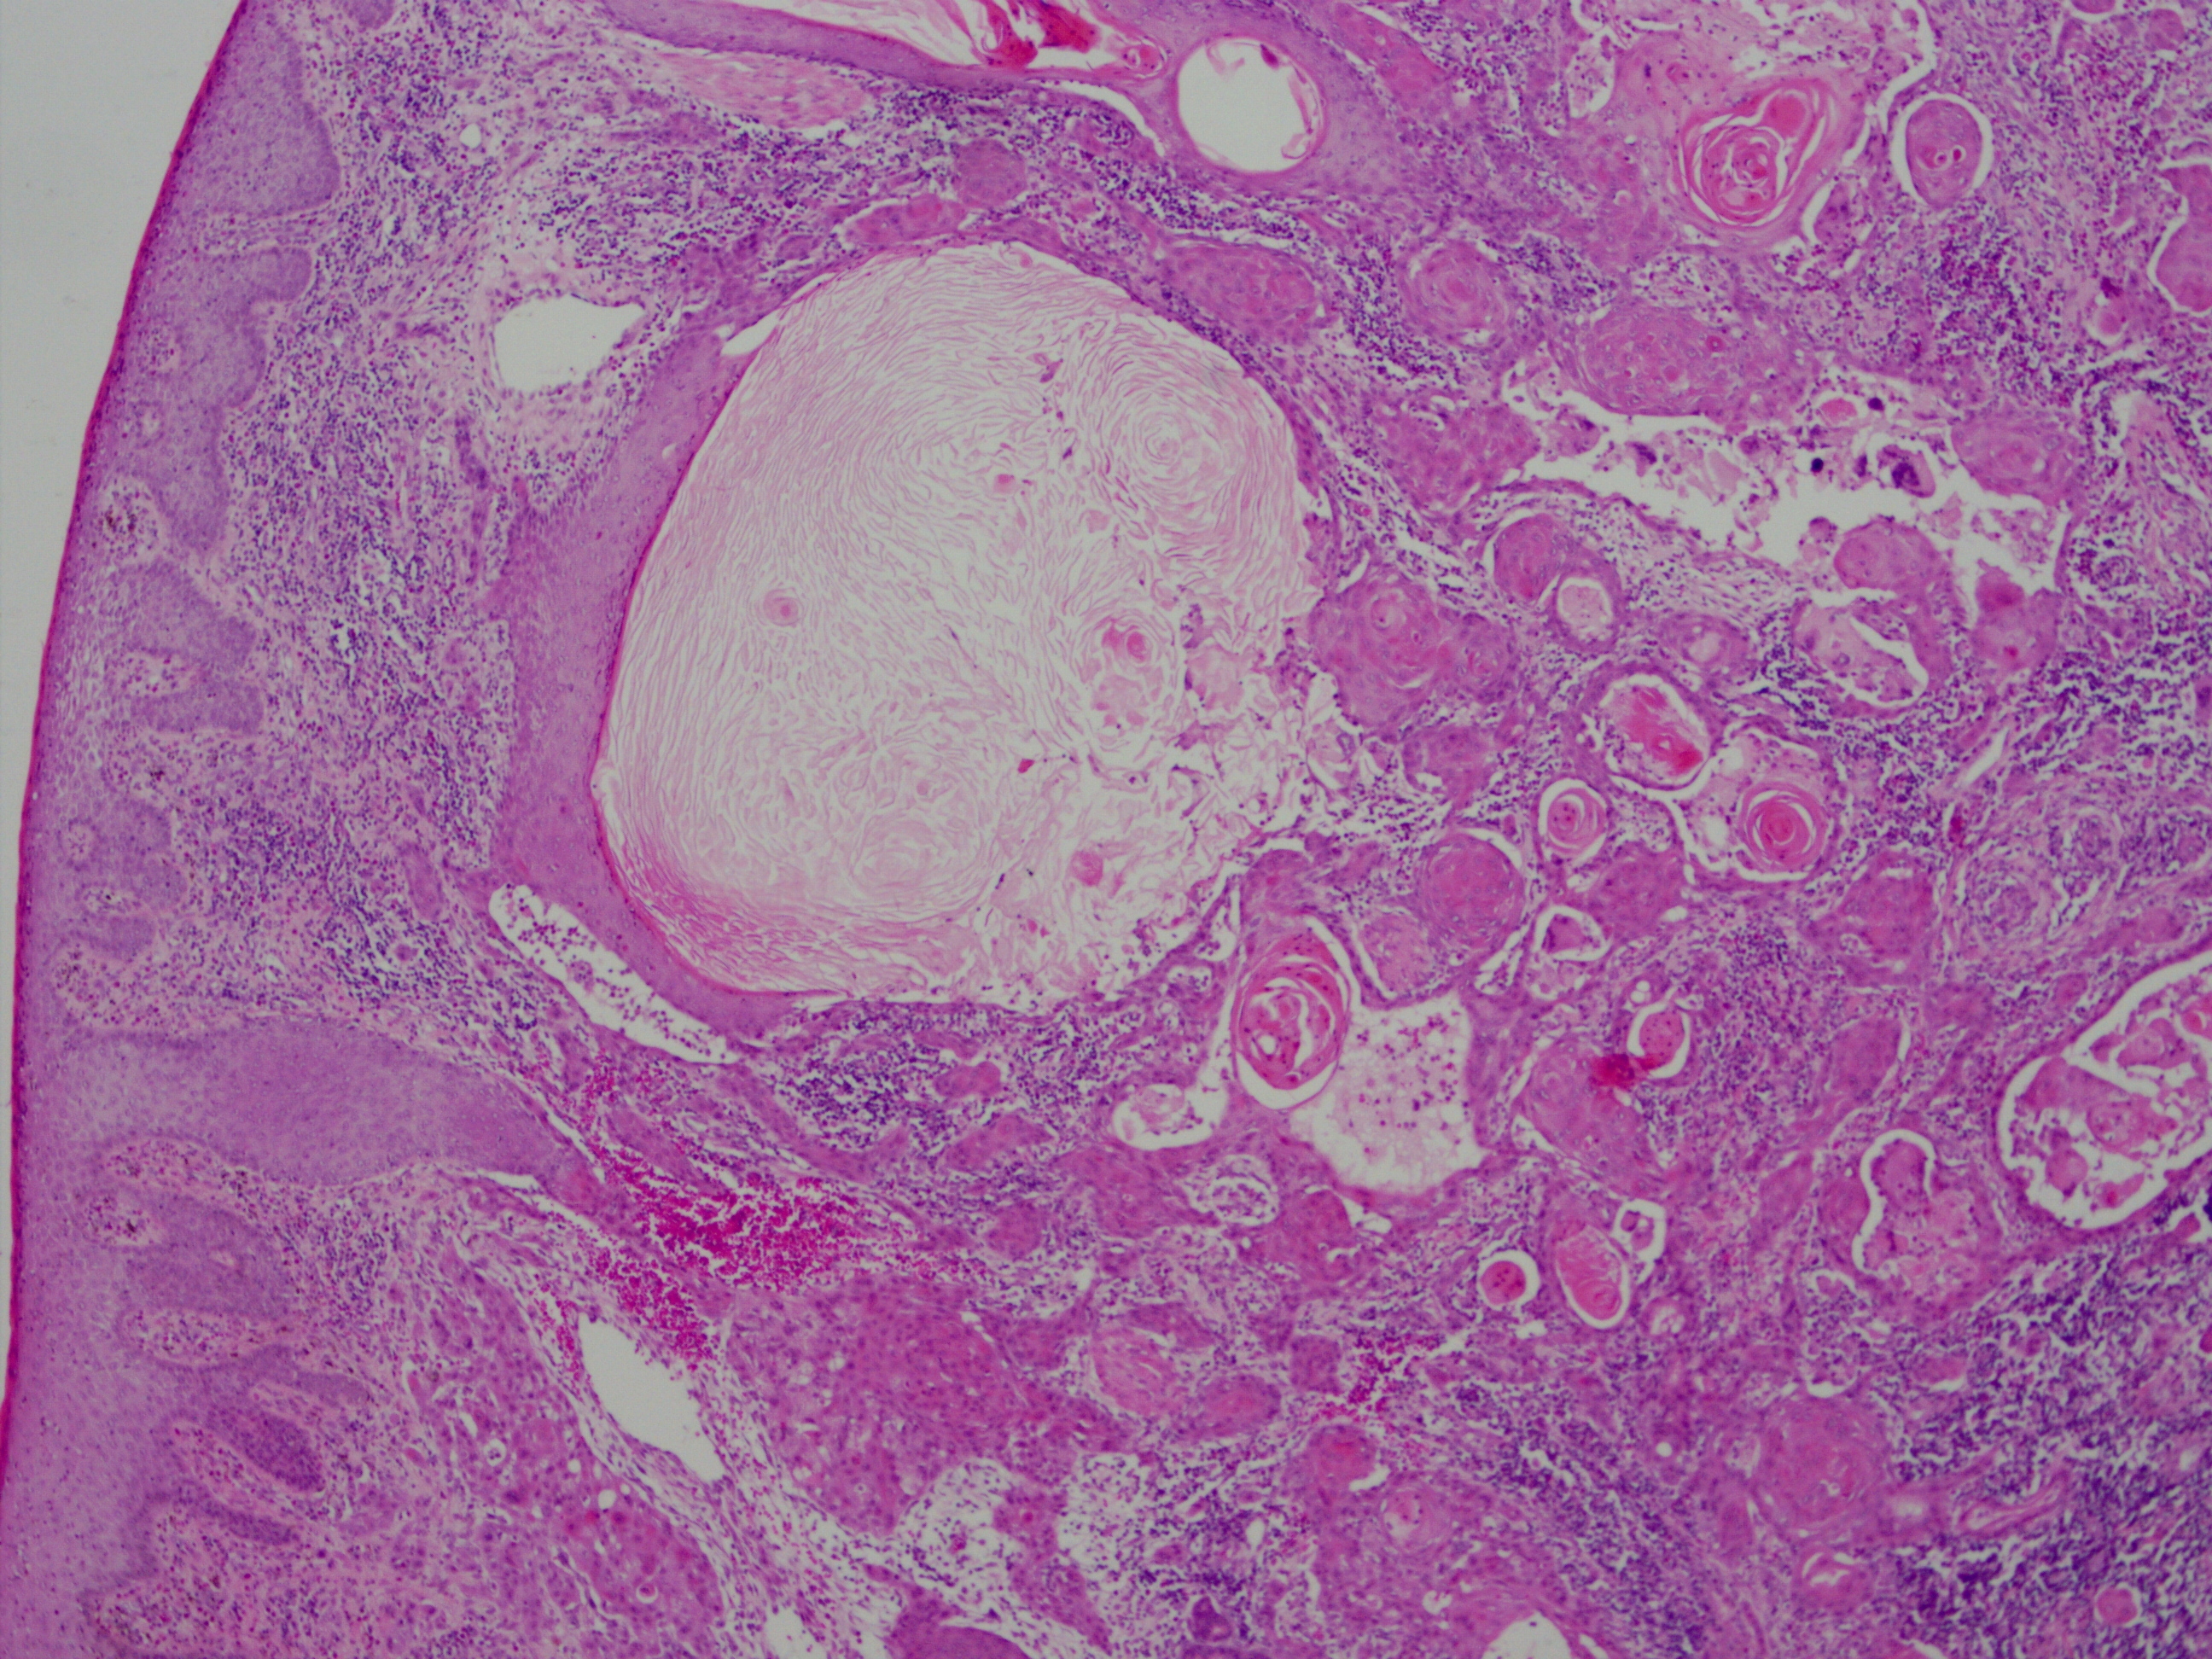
Above: 4x objective.
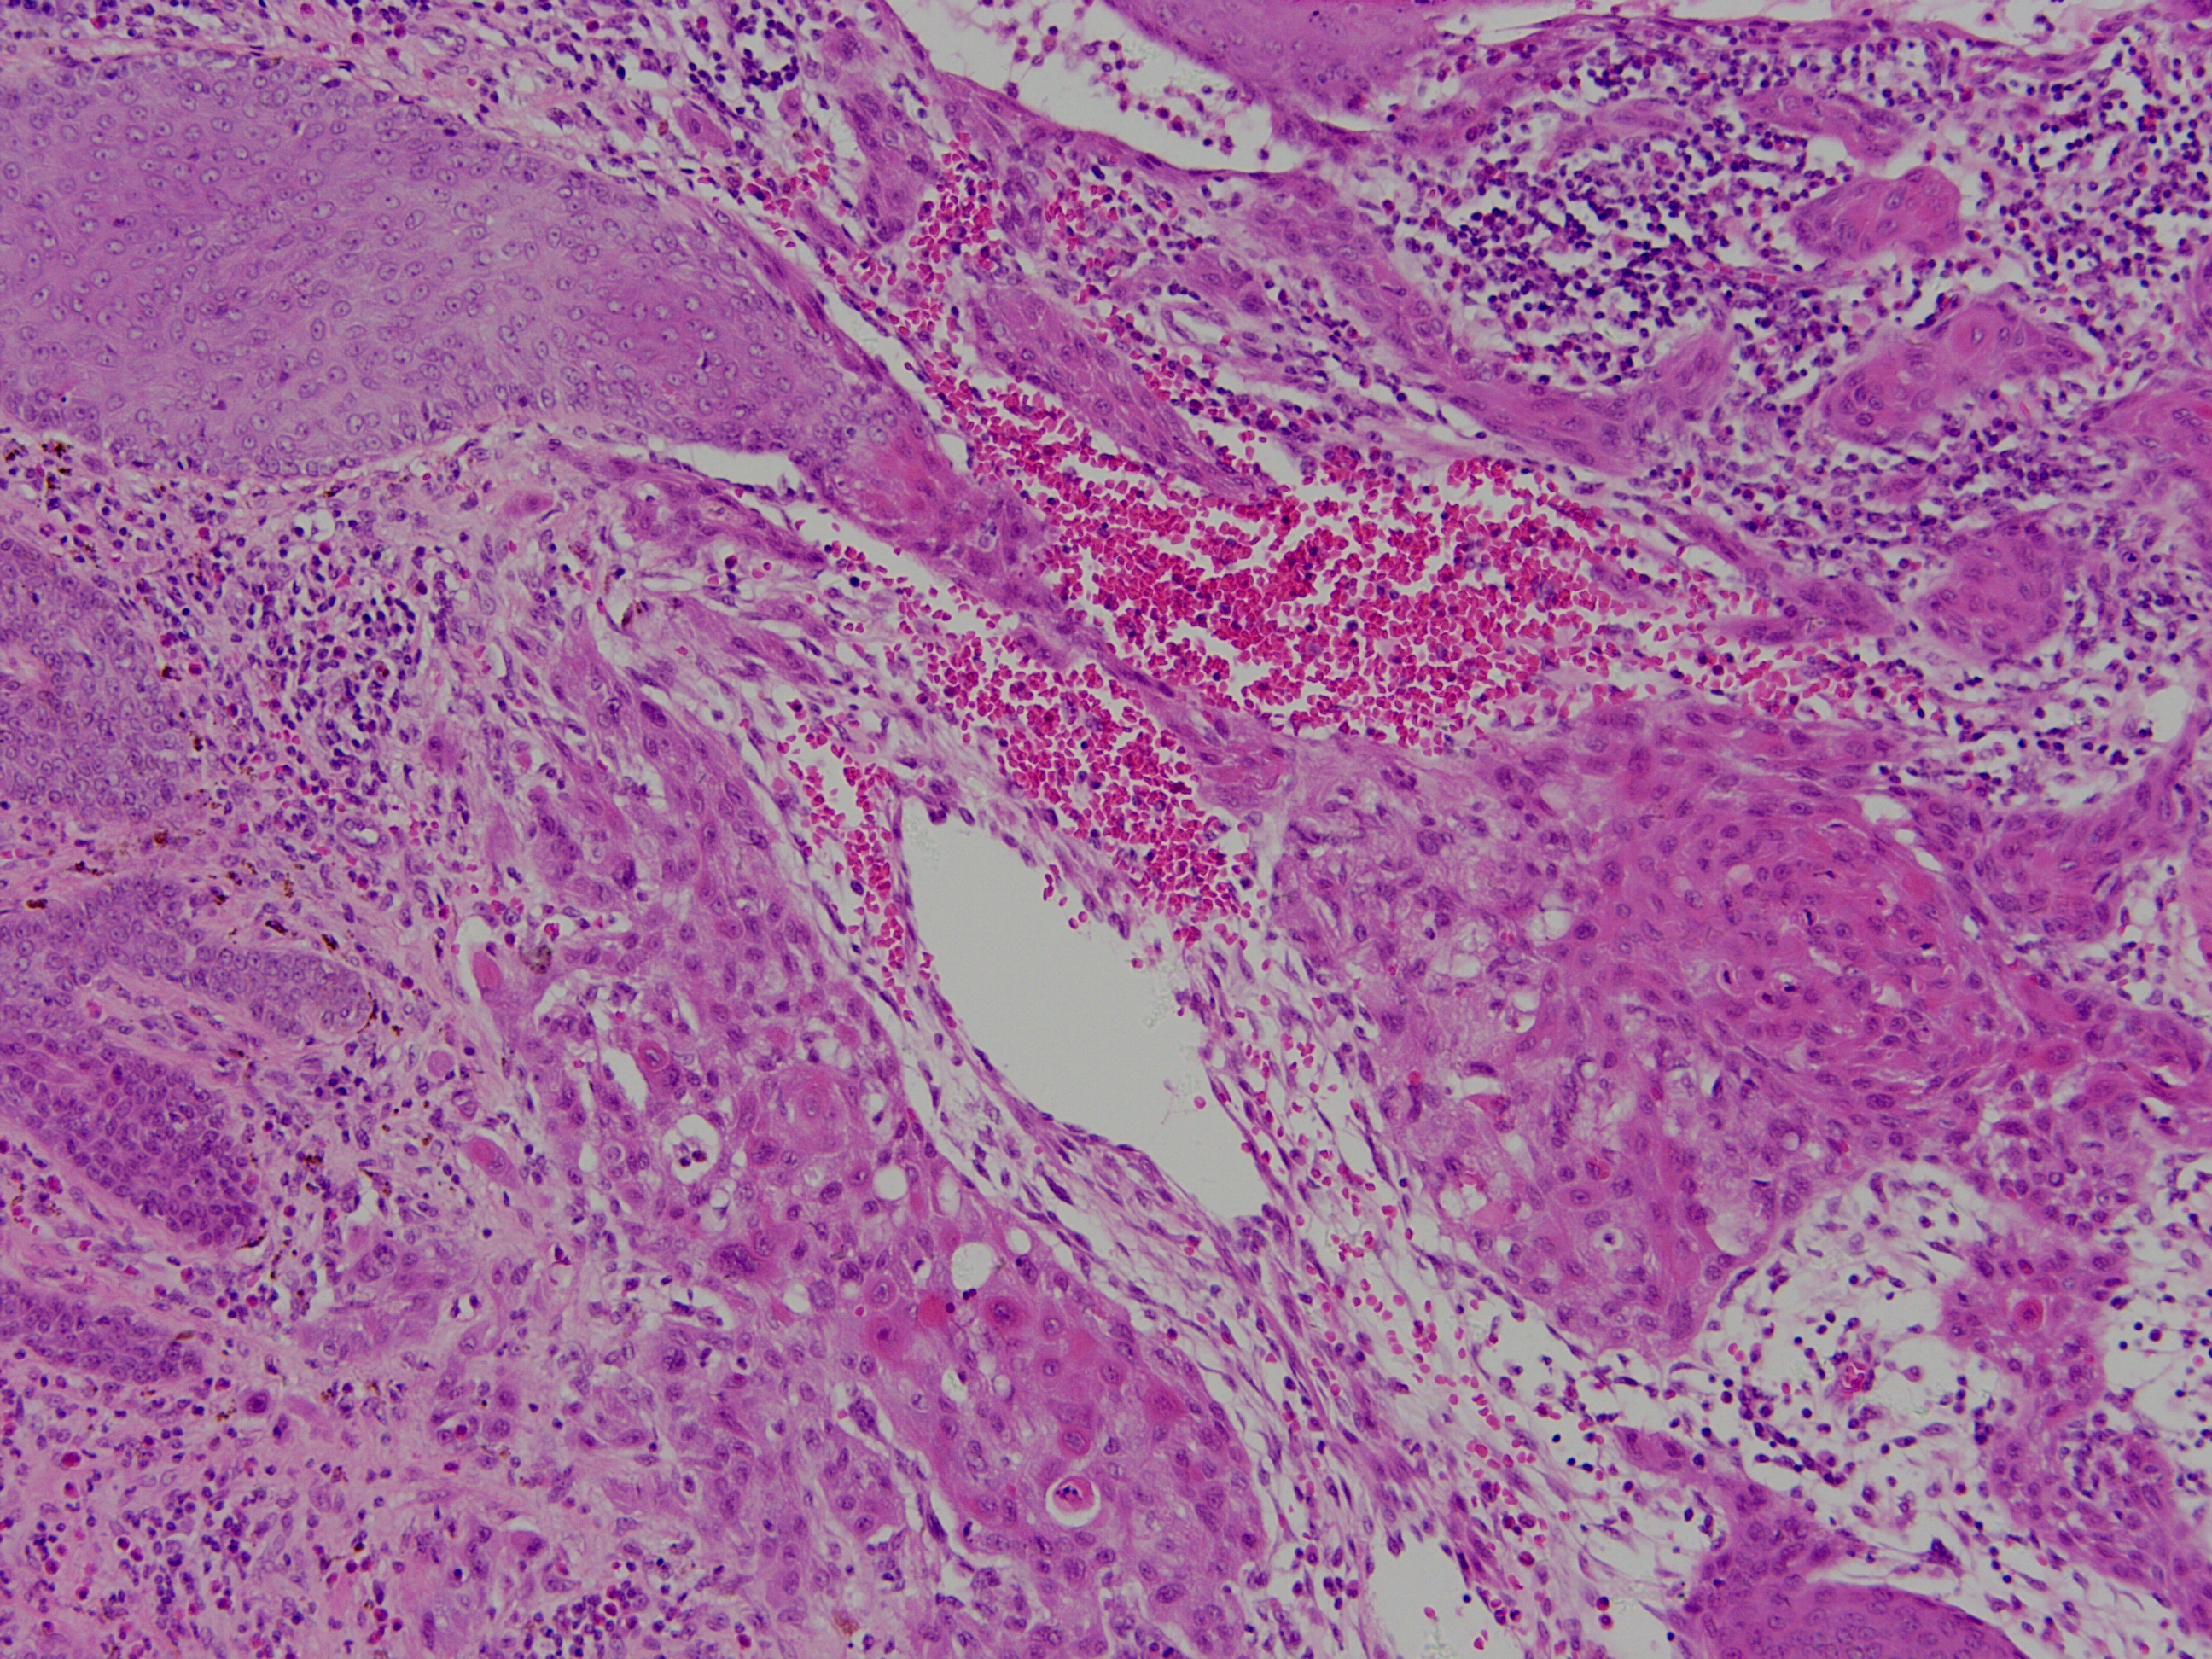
Above: 10x objective.
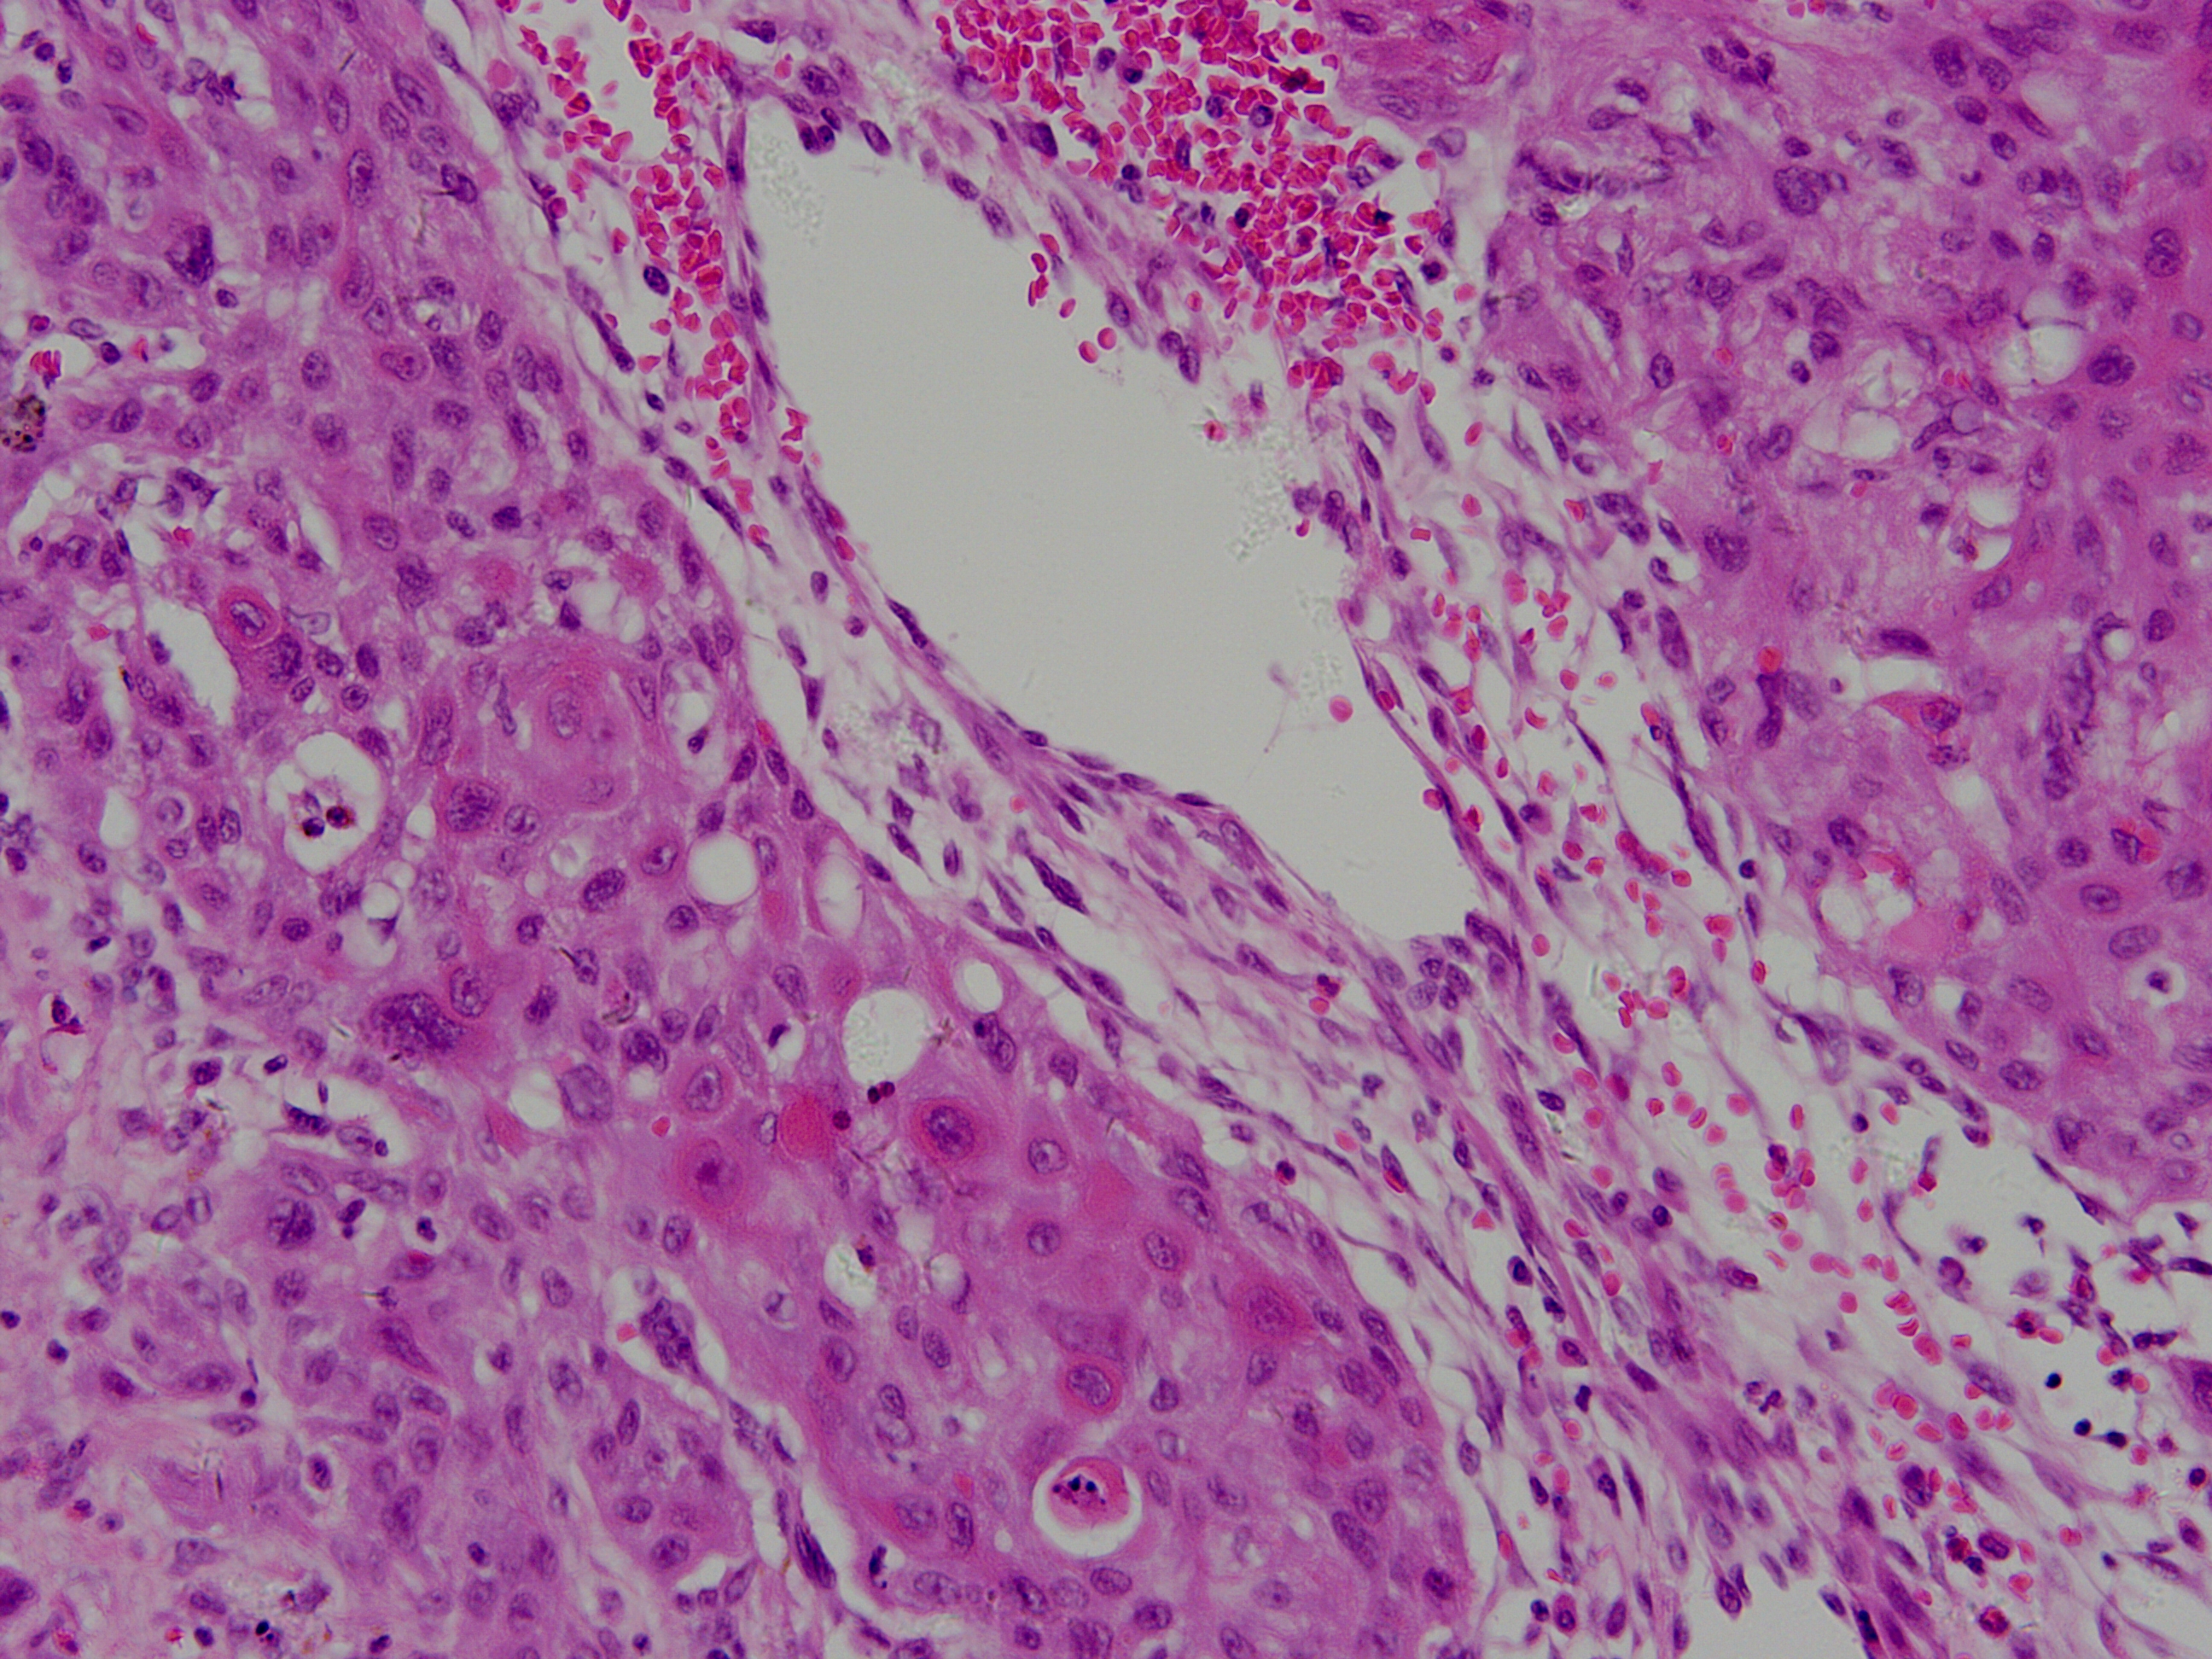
Above: 20x objective.
Hematoxylin and eosin section from the gingiva or jaw, with the lesion photographed through the microscope.
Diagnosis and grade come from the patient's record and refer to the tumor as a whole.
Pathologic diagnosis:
Moderately differentiated oral squamous cell carcinoma.